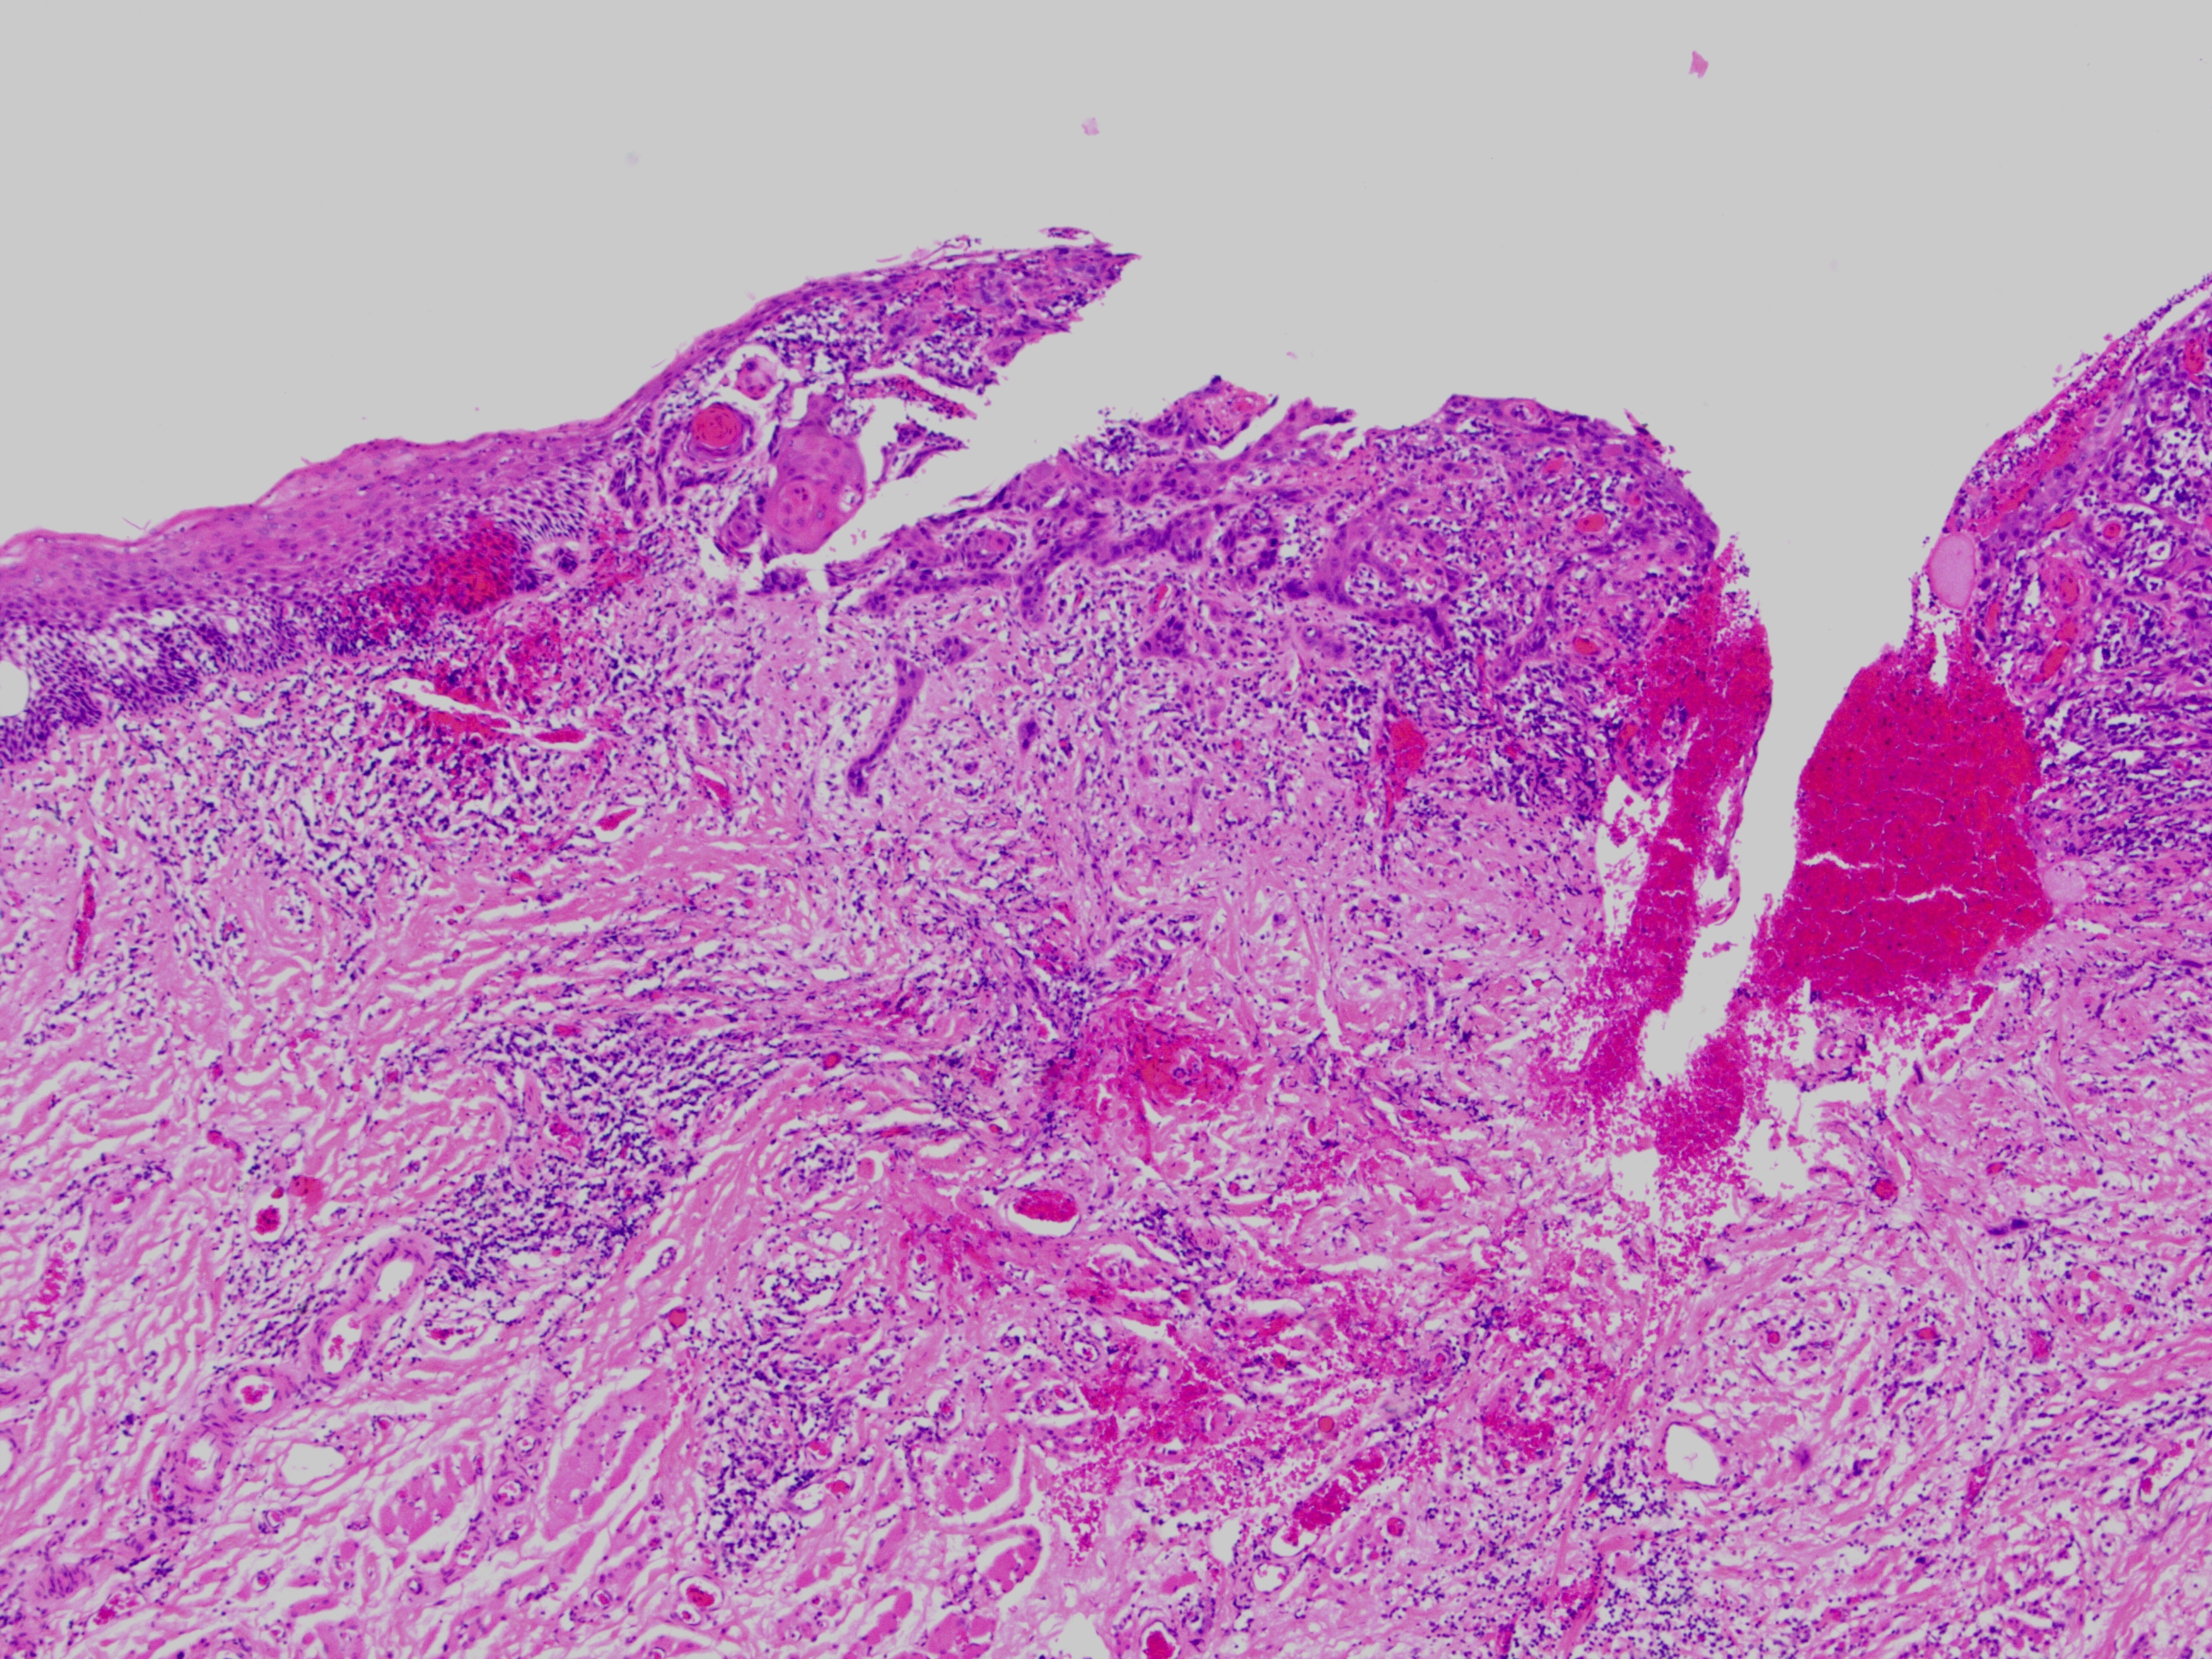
(H&E, original magnification ×40)
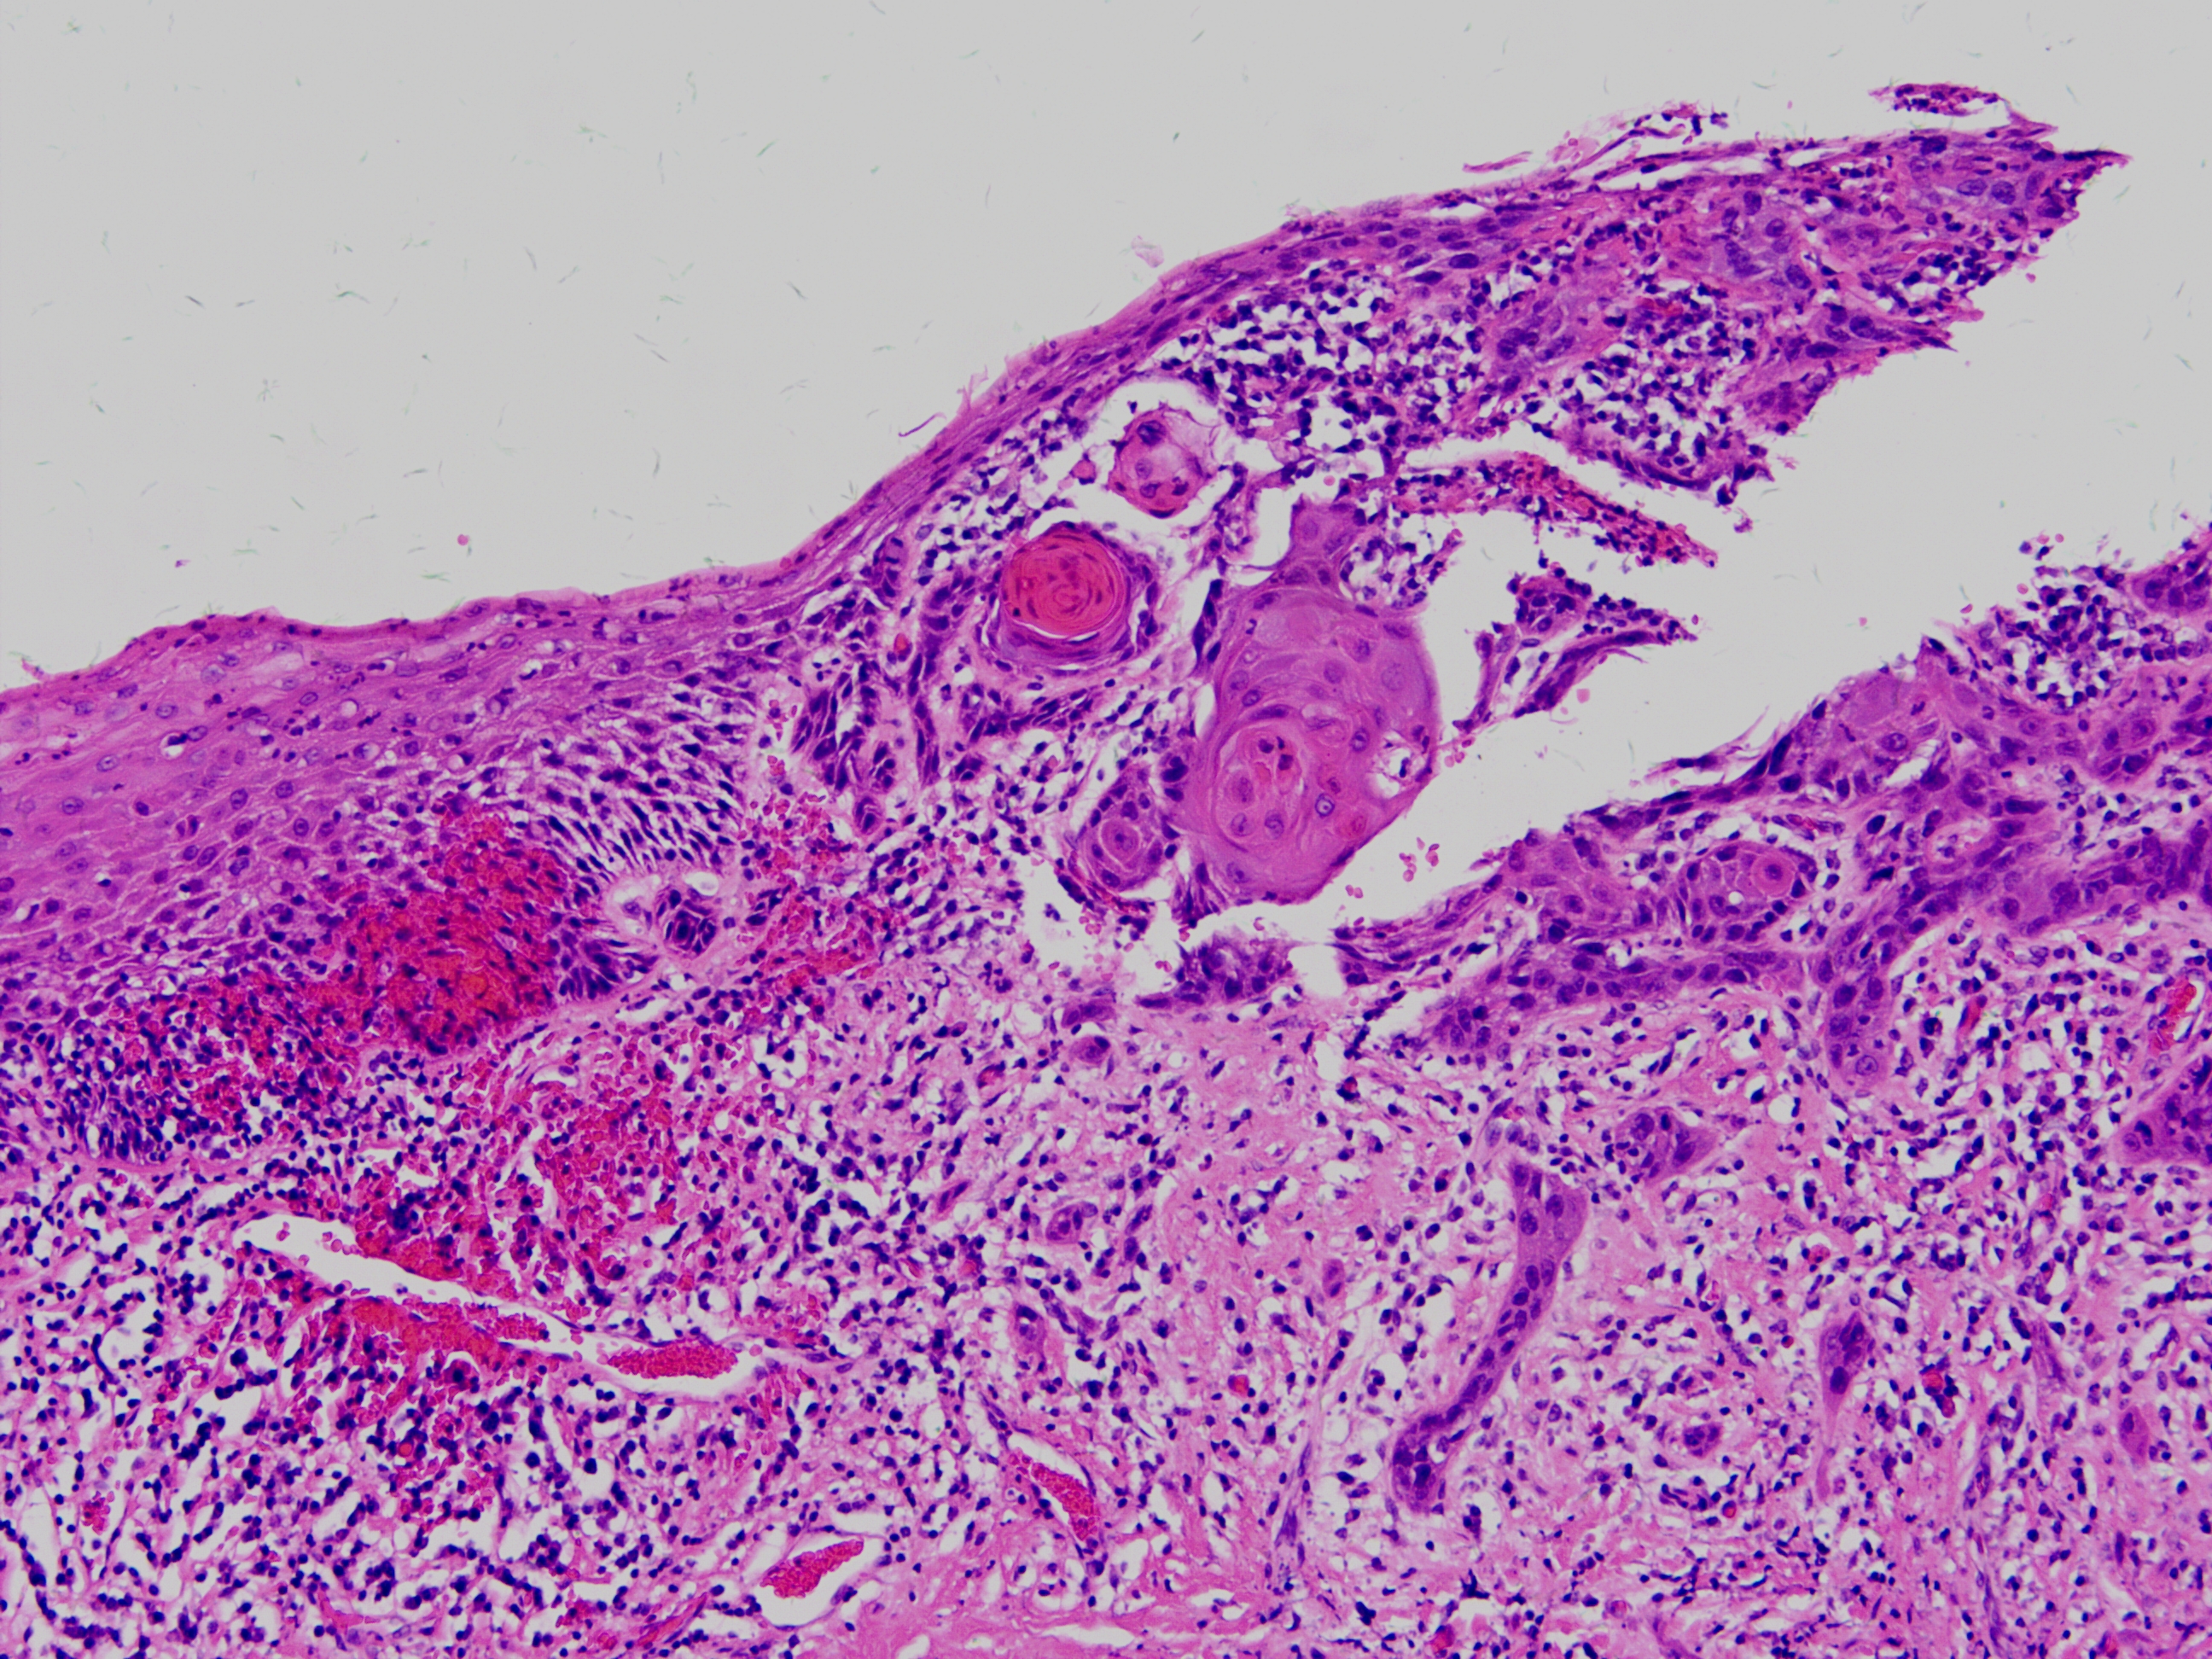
(H&E, original magnification ×100)
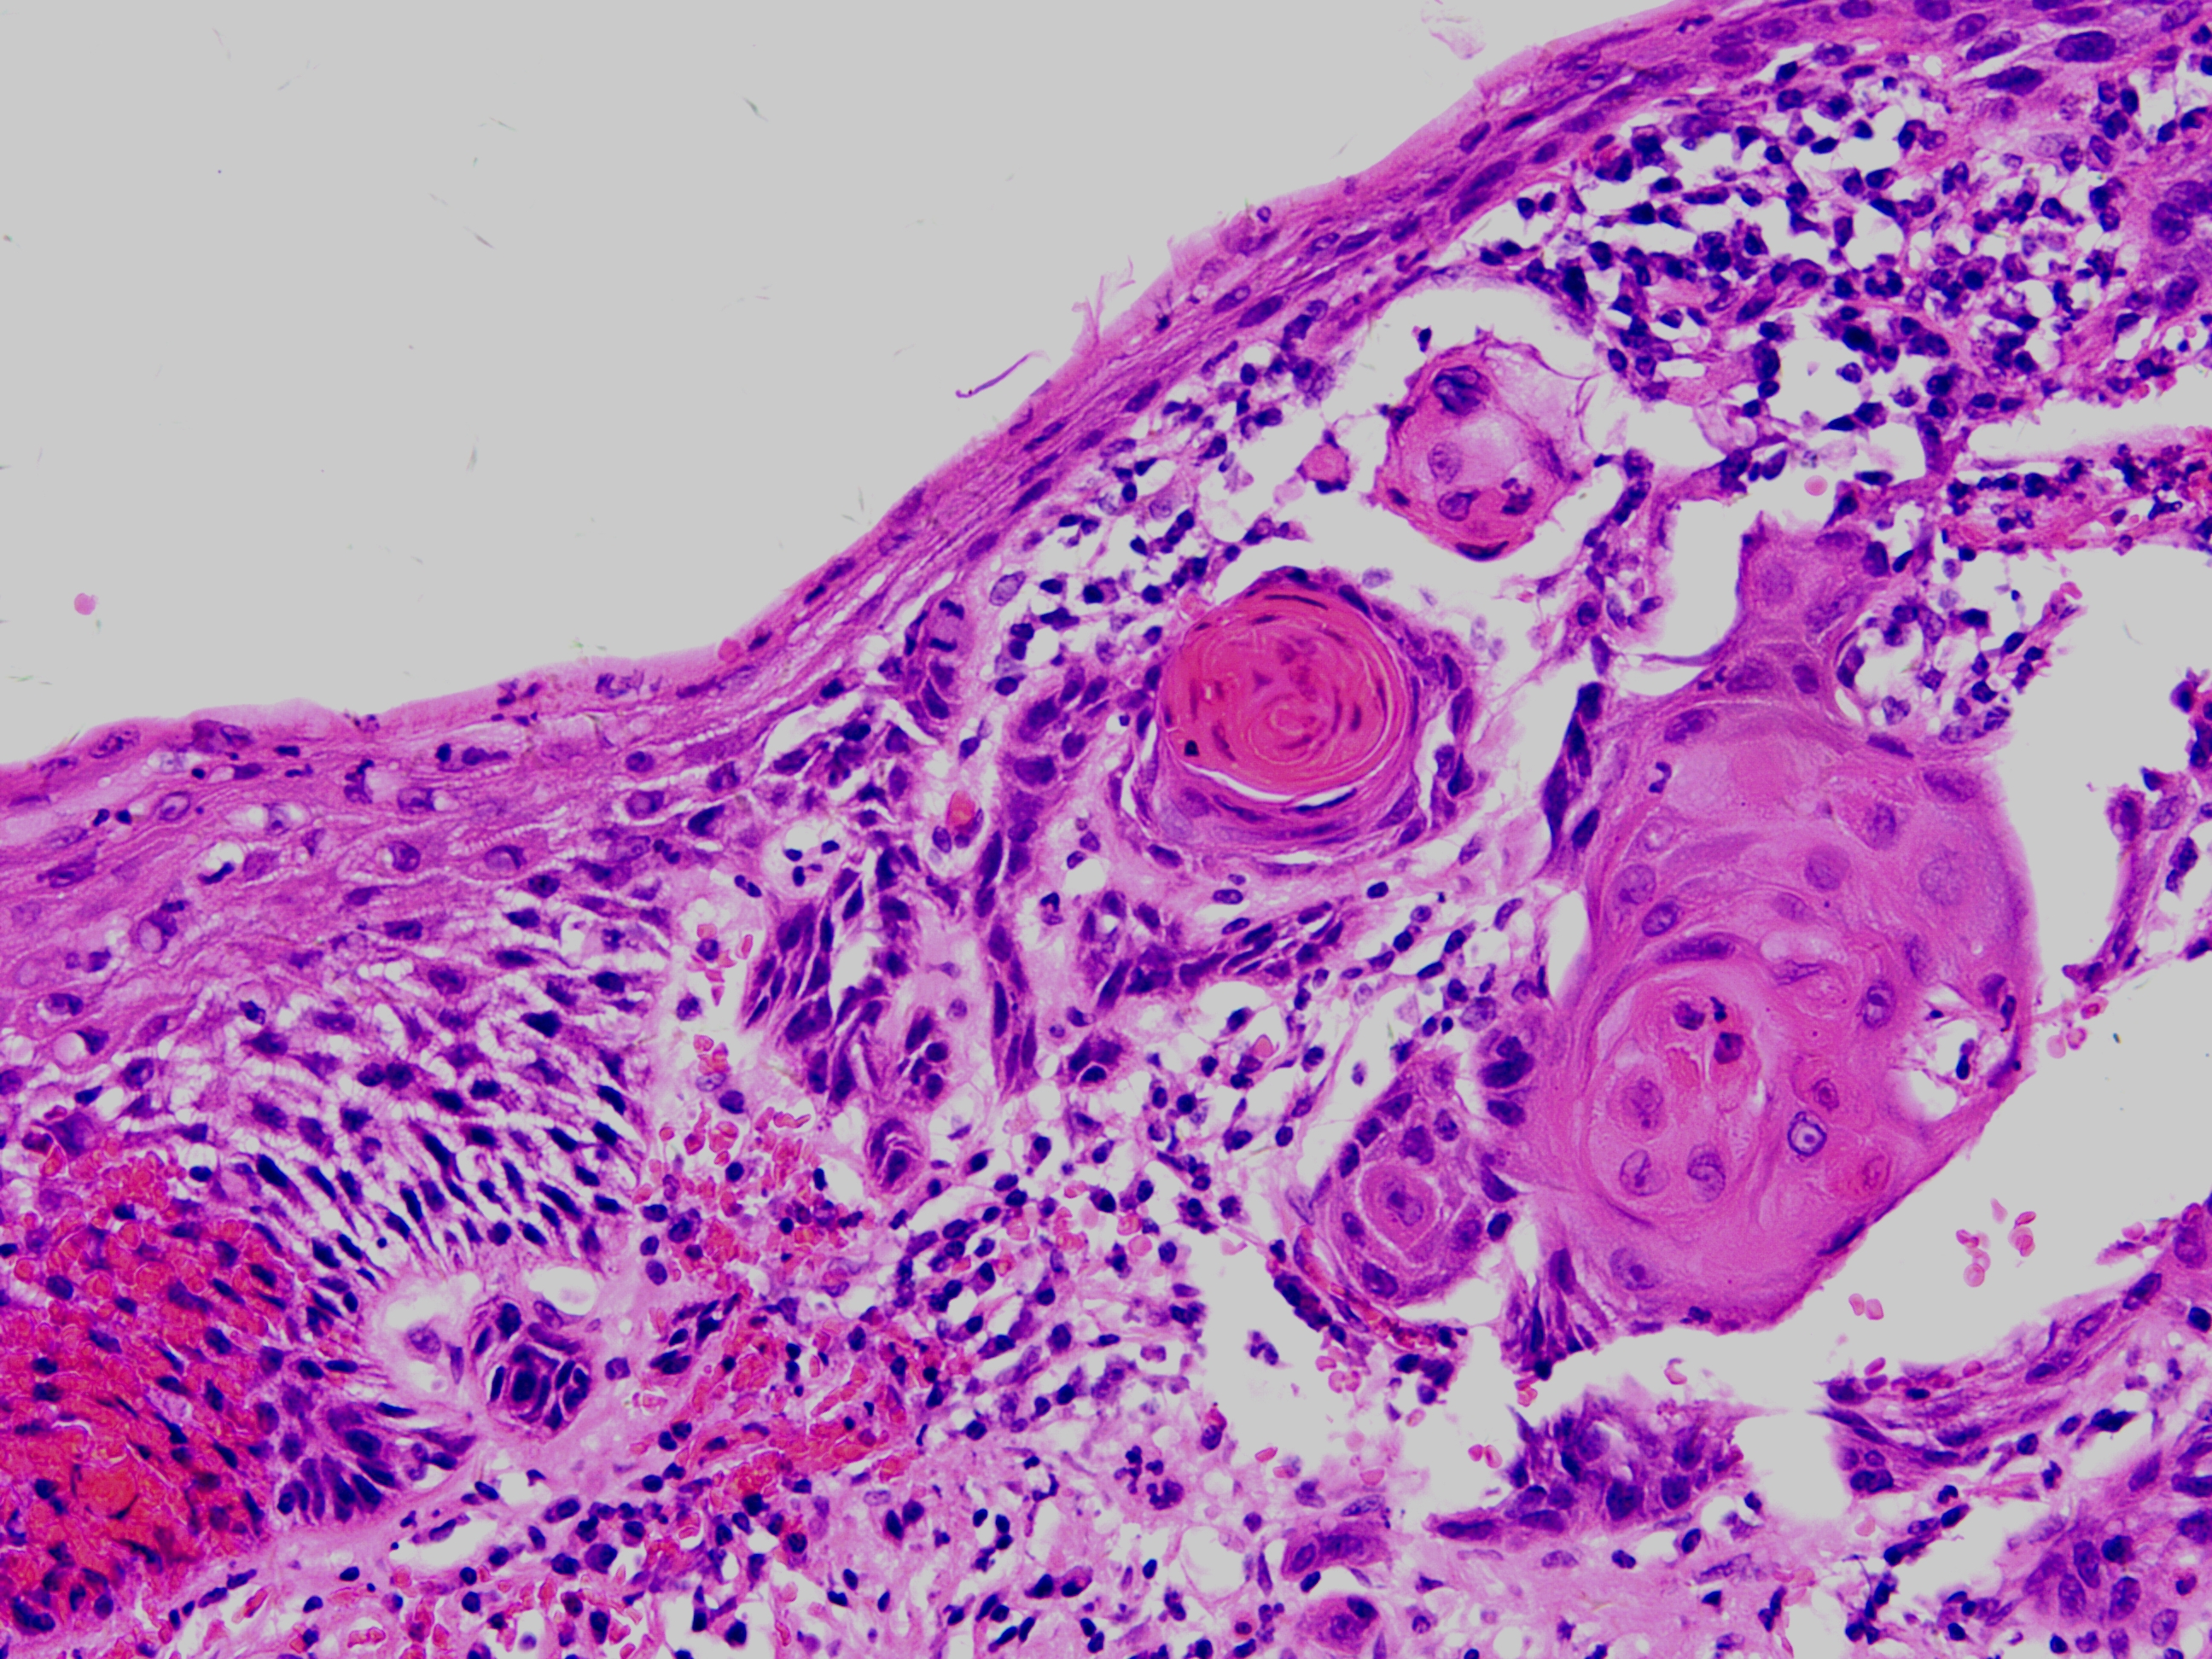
(H&E, original magnification ×200)
Light microscopy, hematoxylin and eosin stain, tissue from the gingiva or jaw. In view is the lesion.
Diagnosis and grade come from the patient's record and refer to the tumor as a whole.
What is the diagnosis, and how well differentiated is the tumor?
Oral squamous cell carcinoma, moderately differentiated.